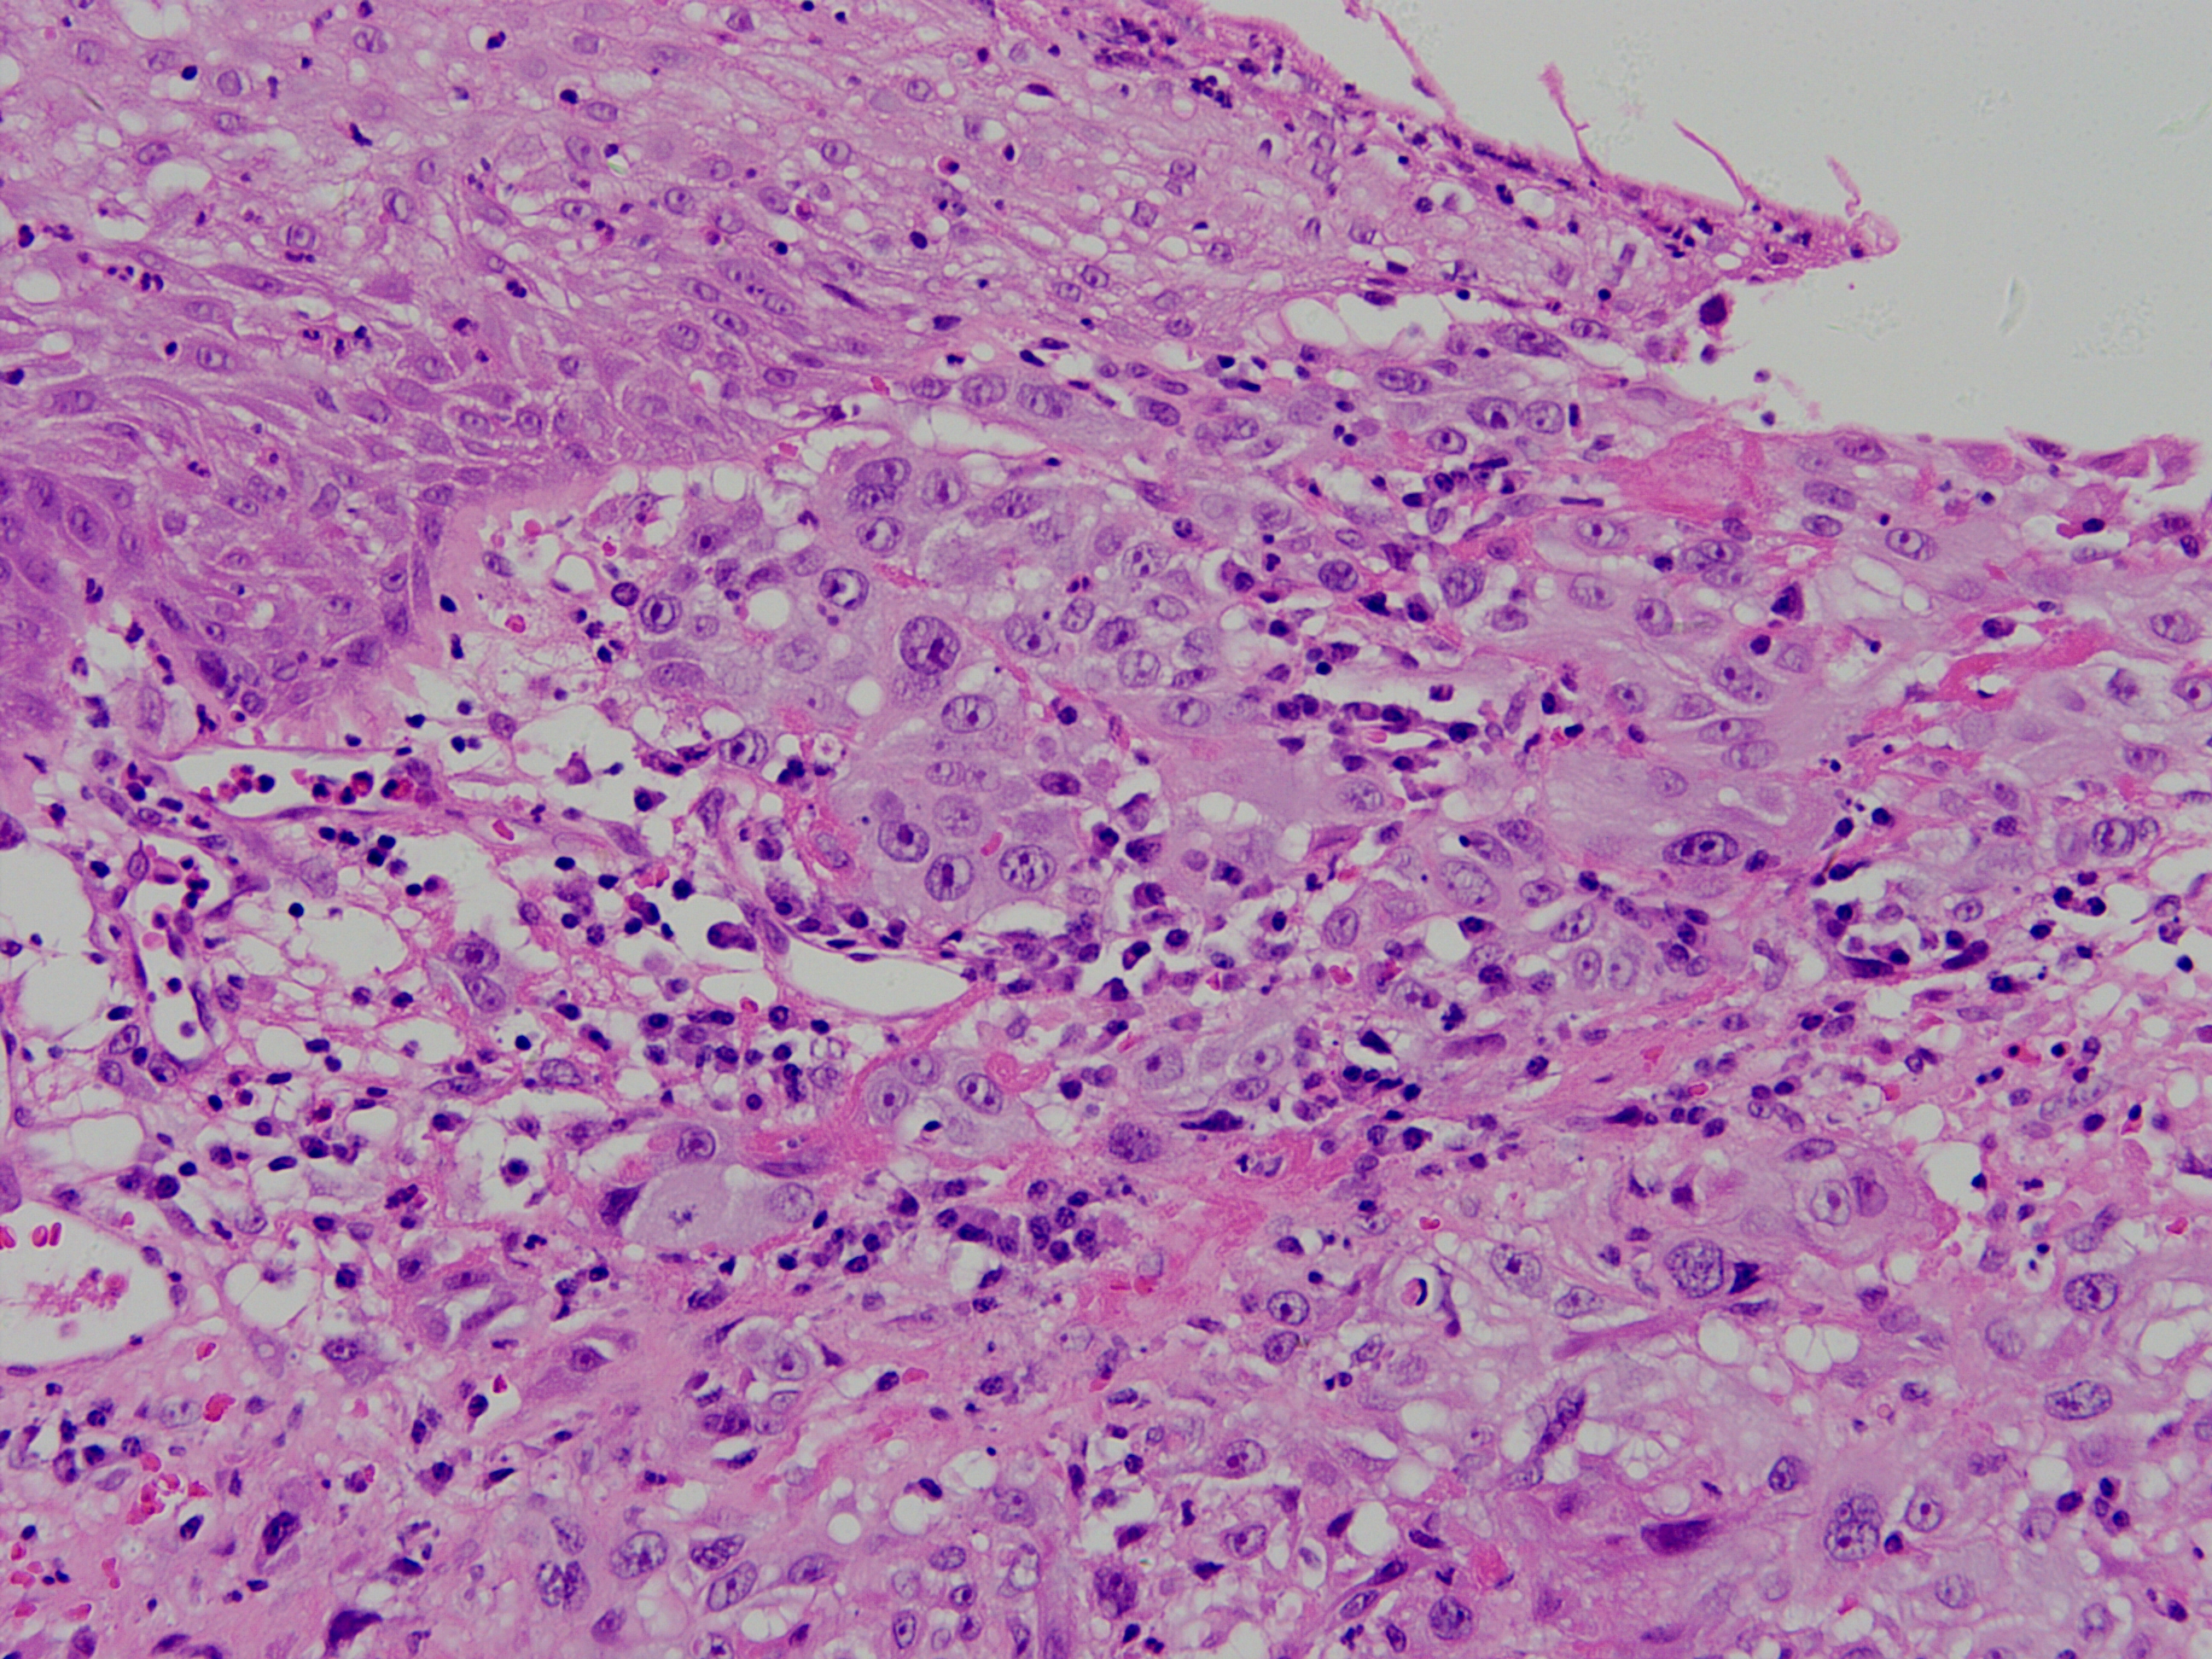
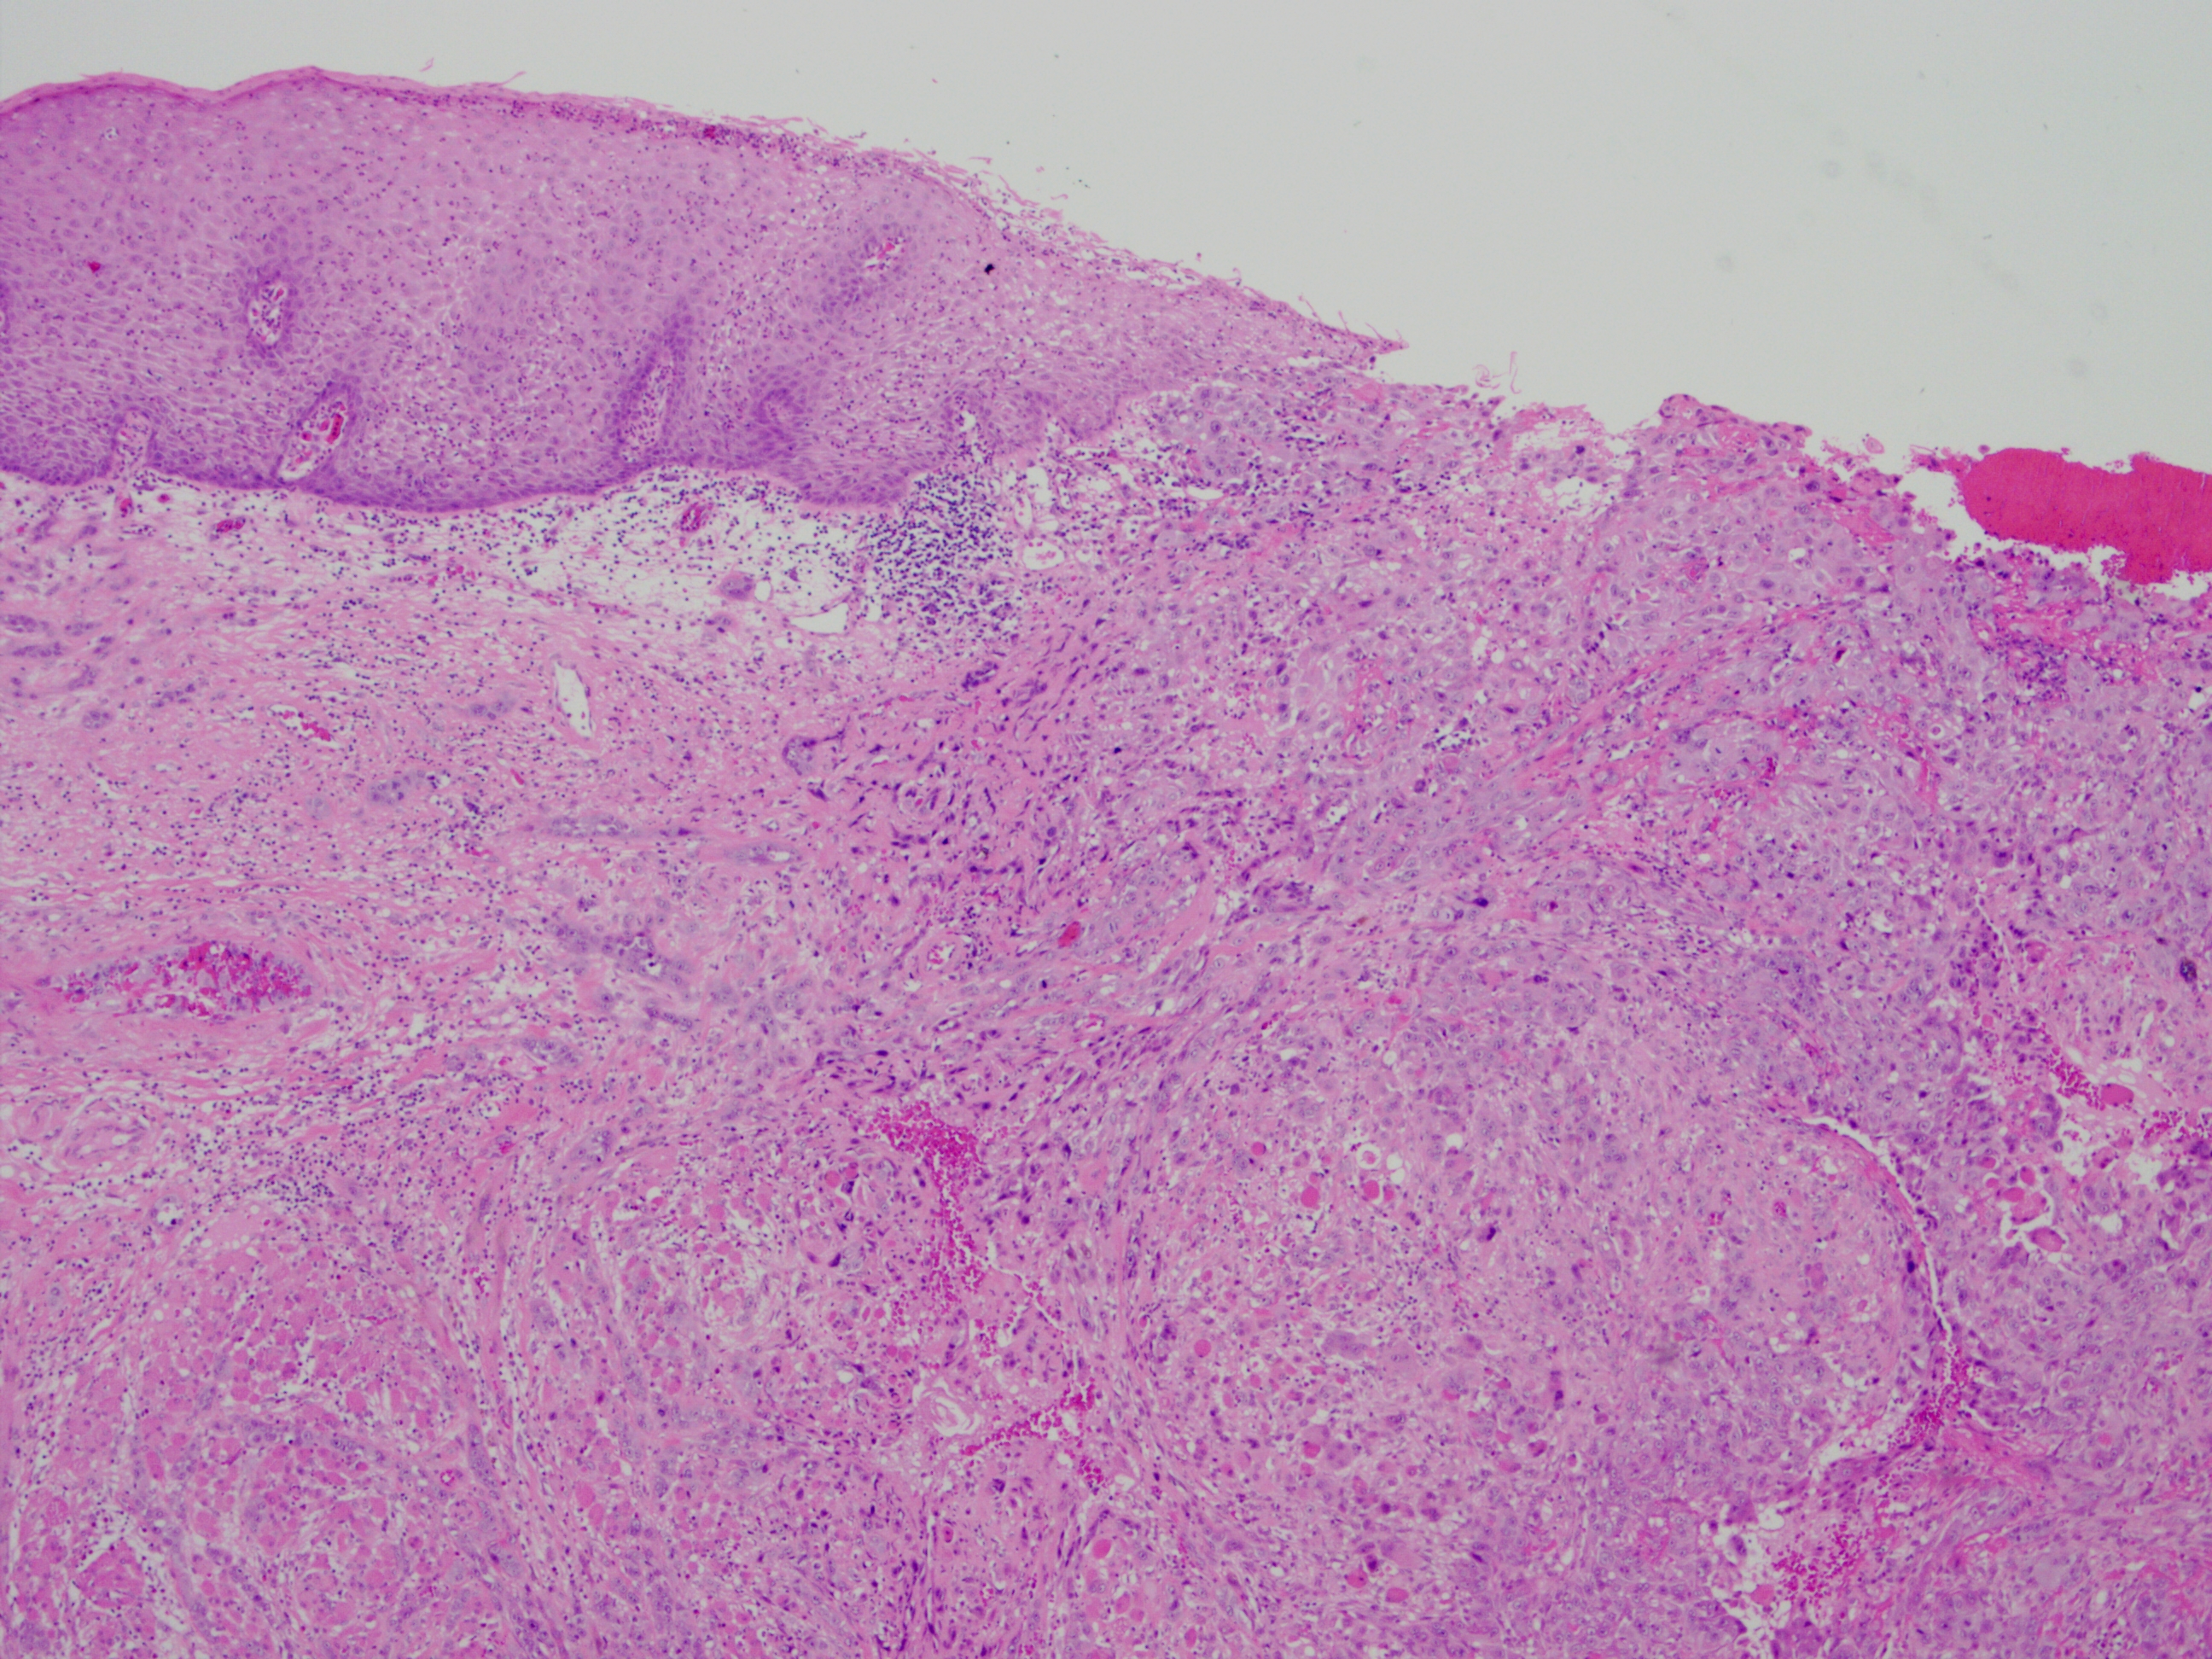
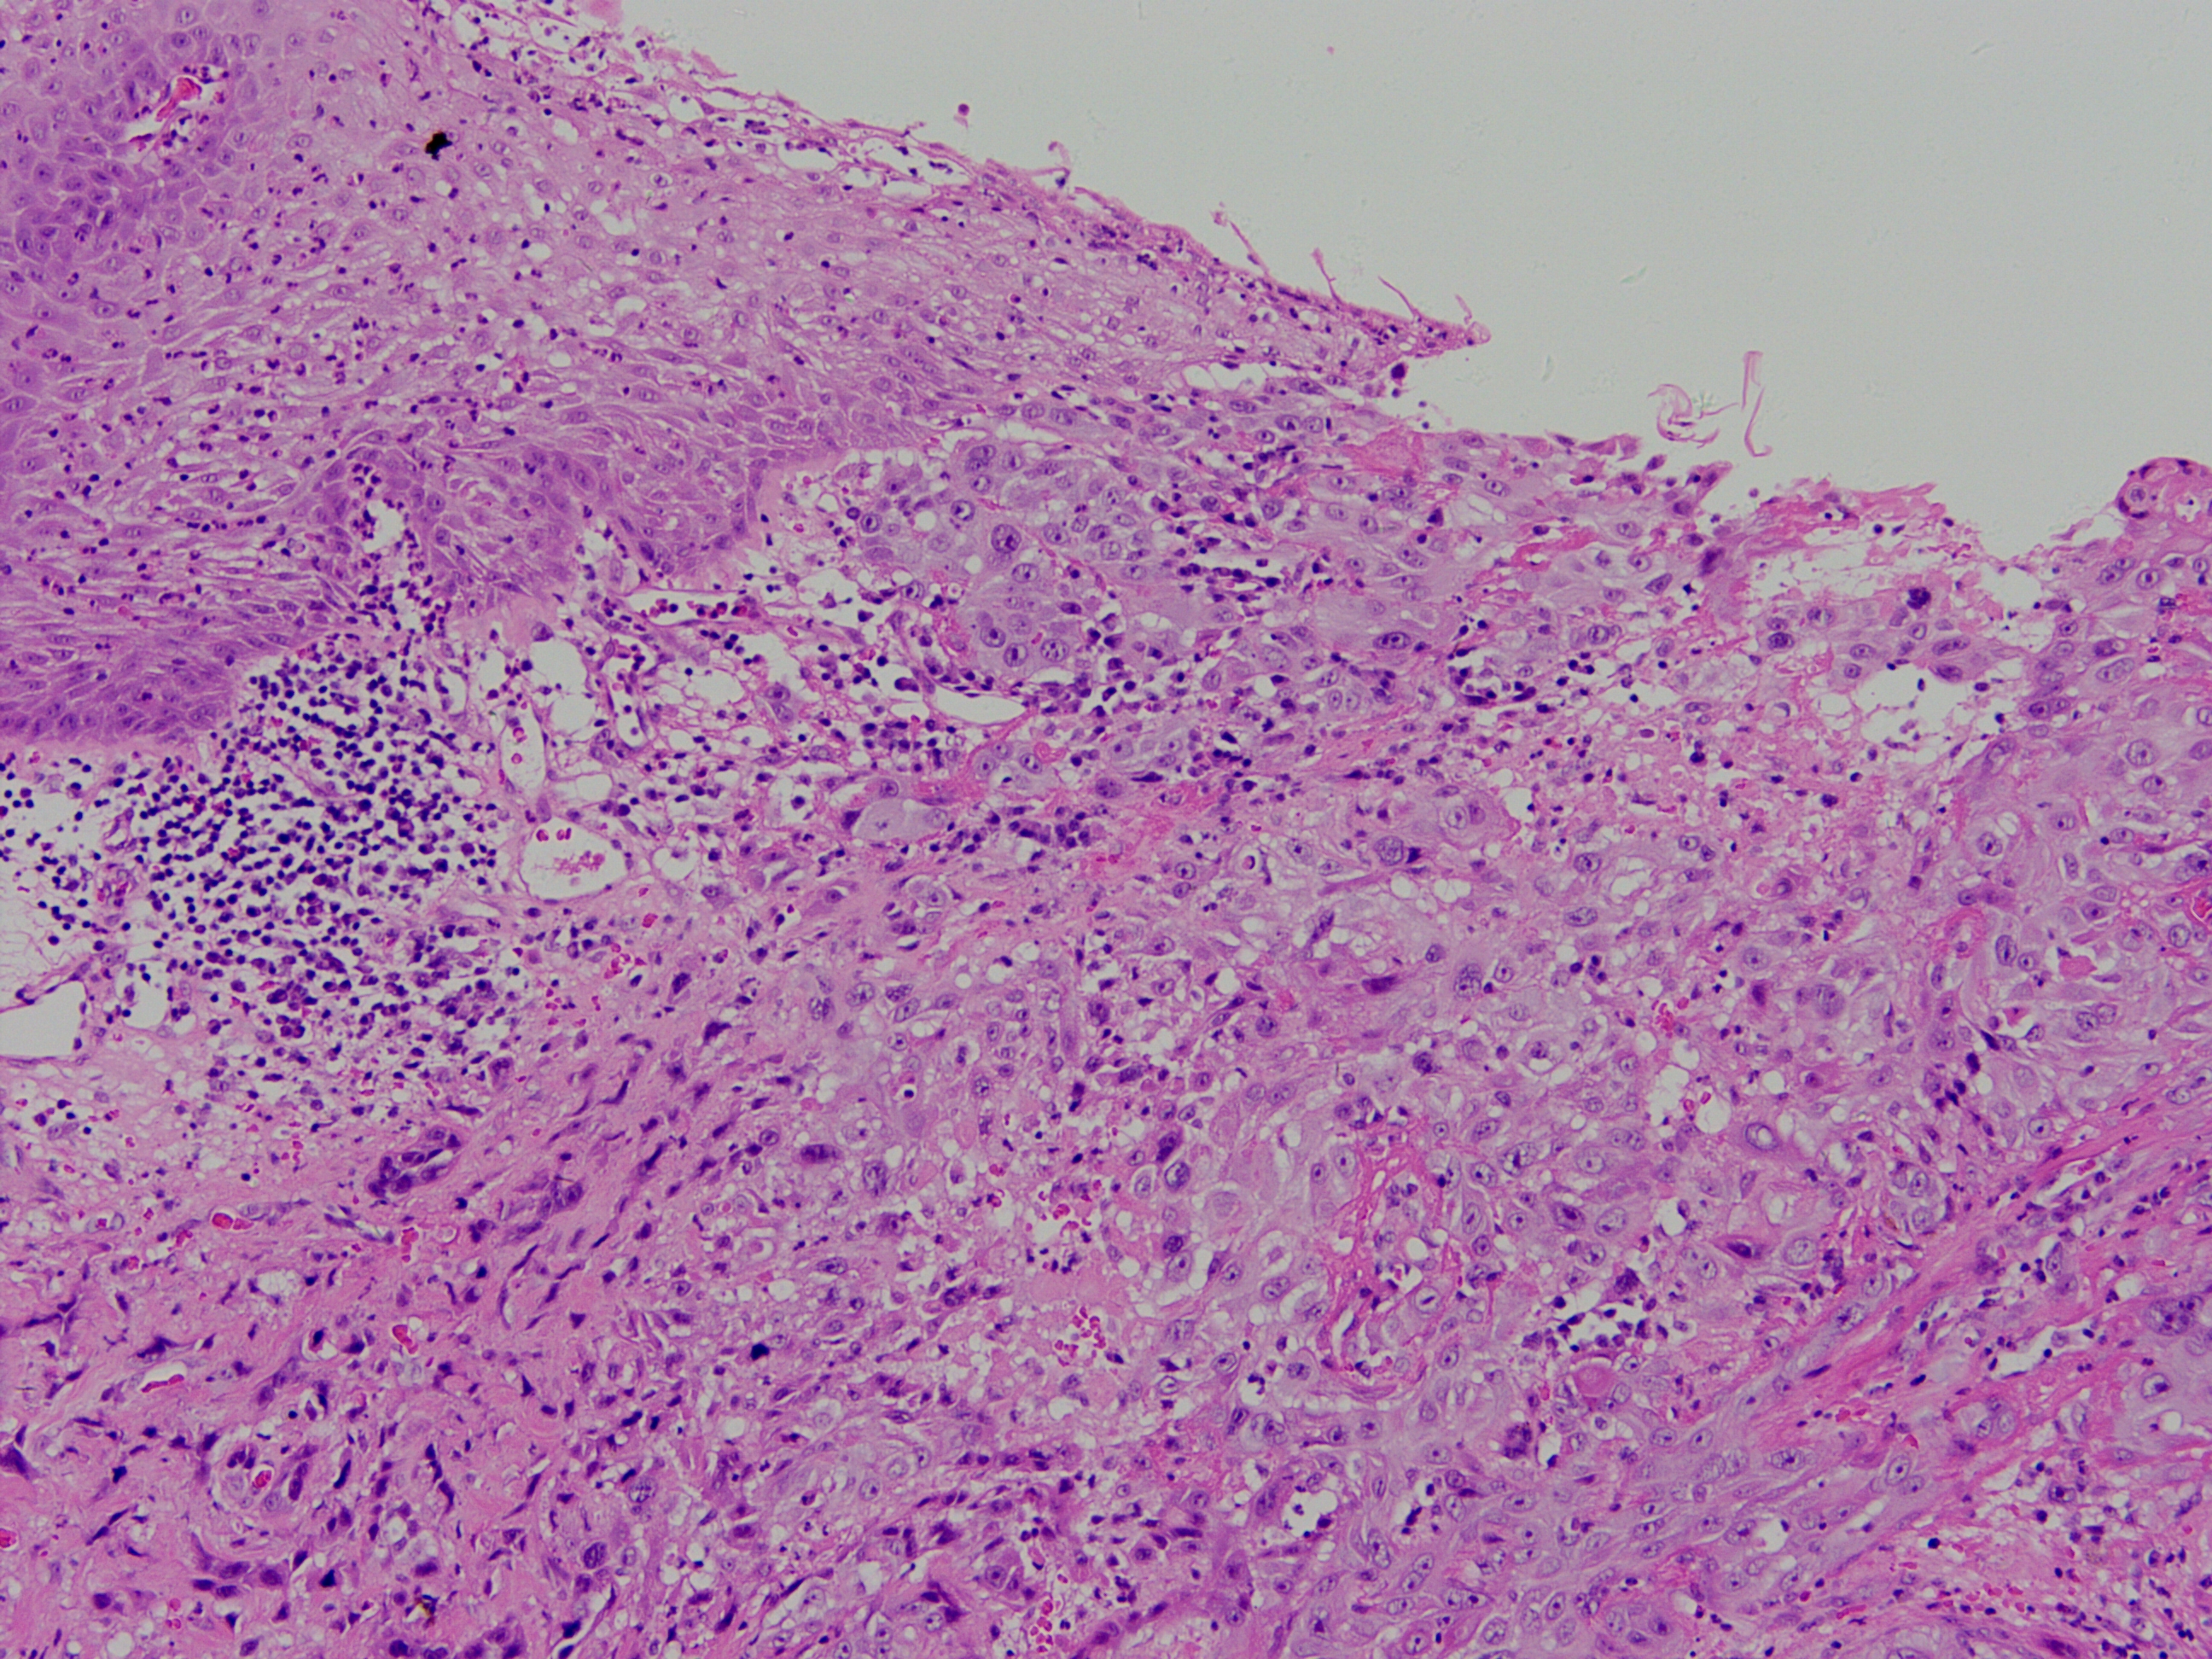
Three microscope photos at total magnifications of 200×, 40× and 100×, in that order: a lesion removed from the tongue, stained with H&E, showing the tumor.
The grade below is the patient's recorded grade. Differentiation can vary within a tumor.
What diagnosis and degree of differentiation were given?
Poorly differentiated squamous cell carcinoma of the tongue.